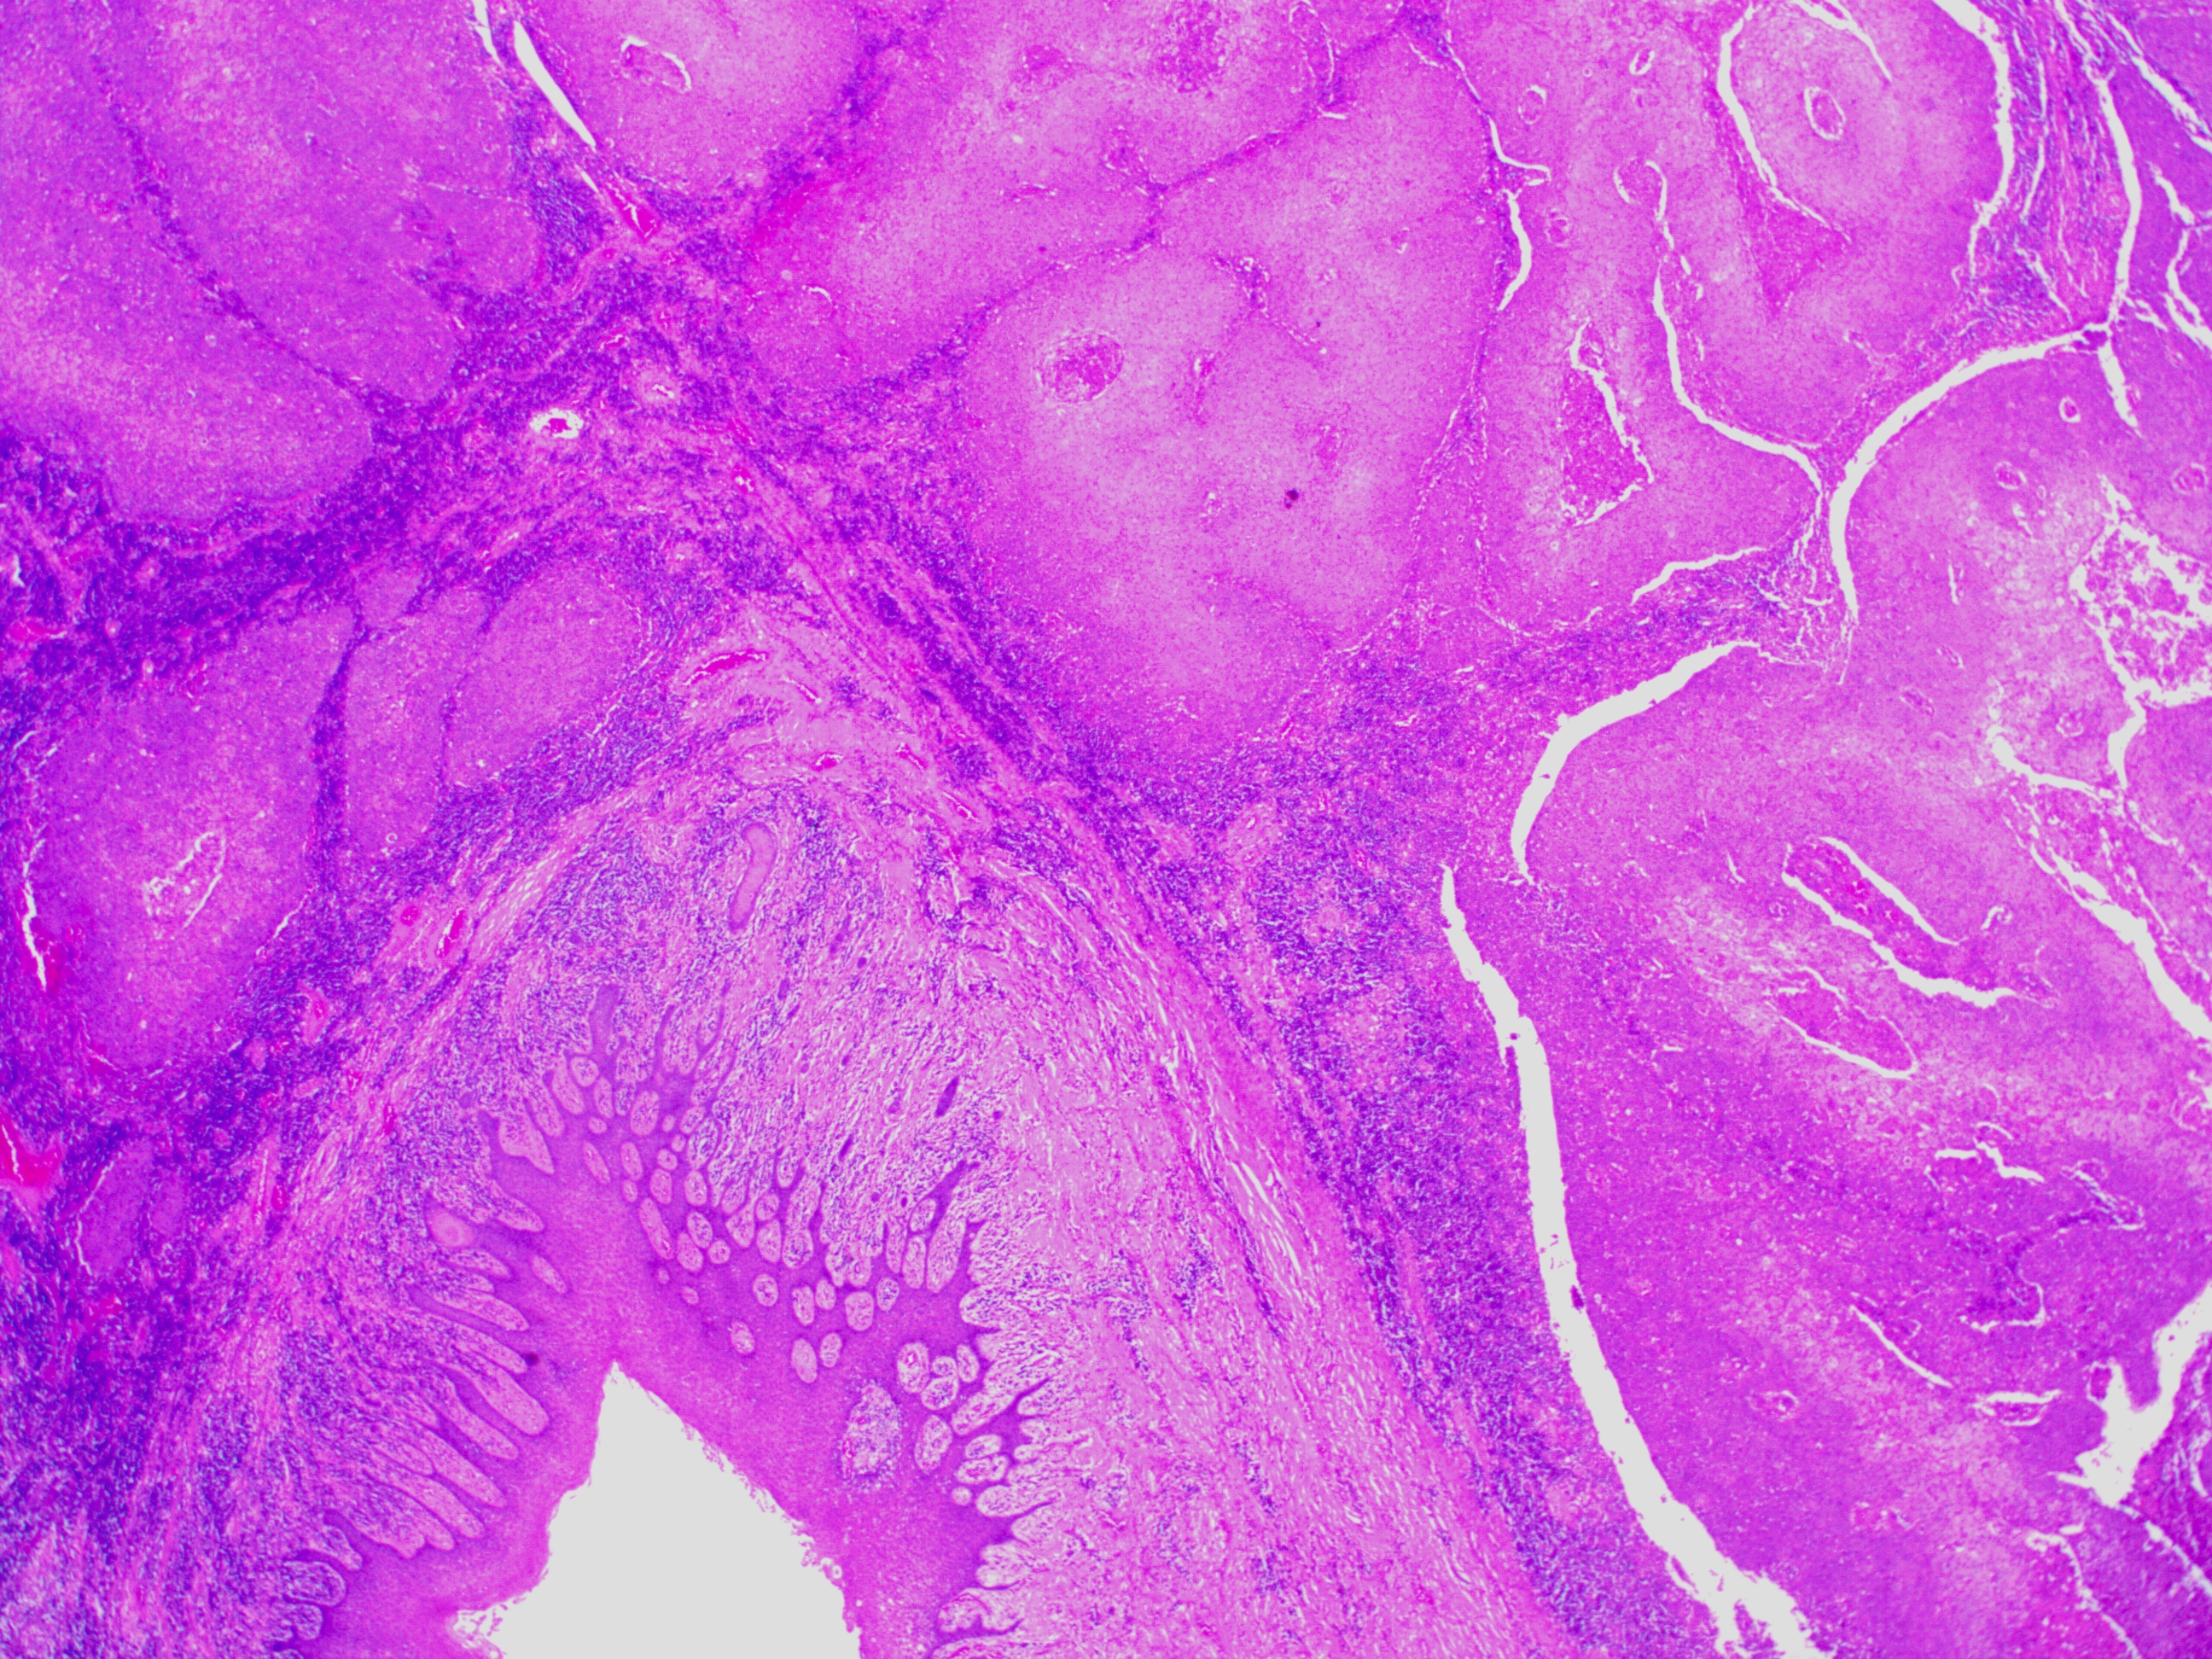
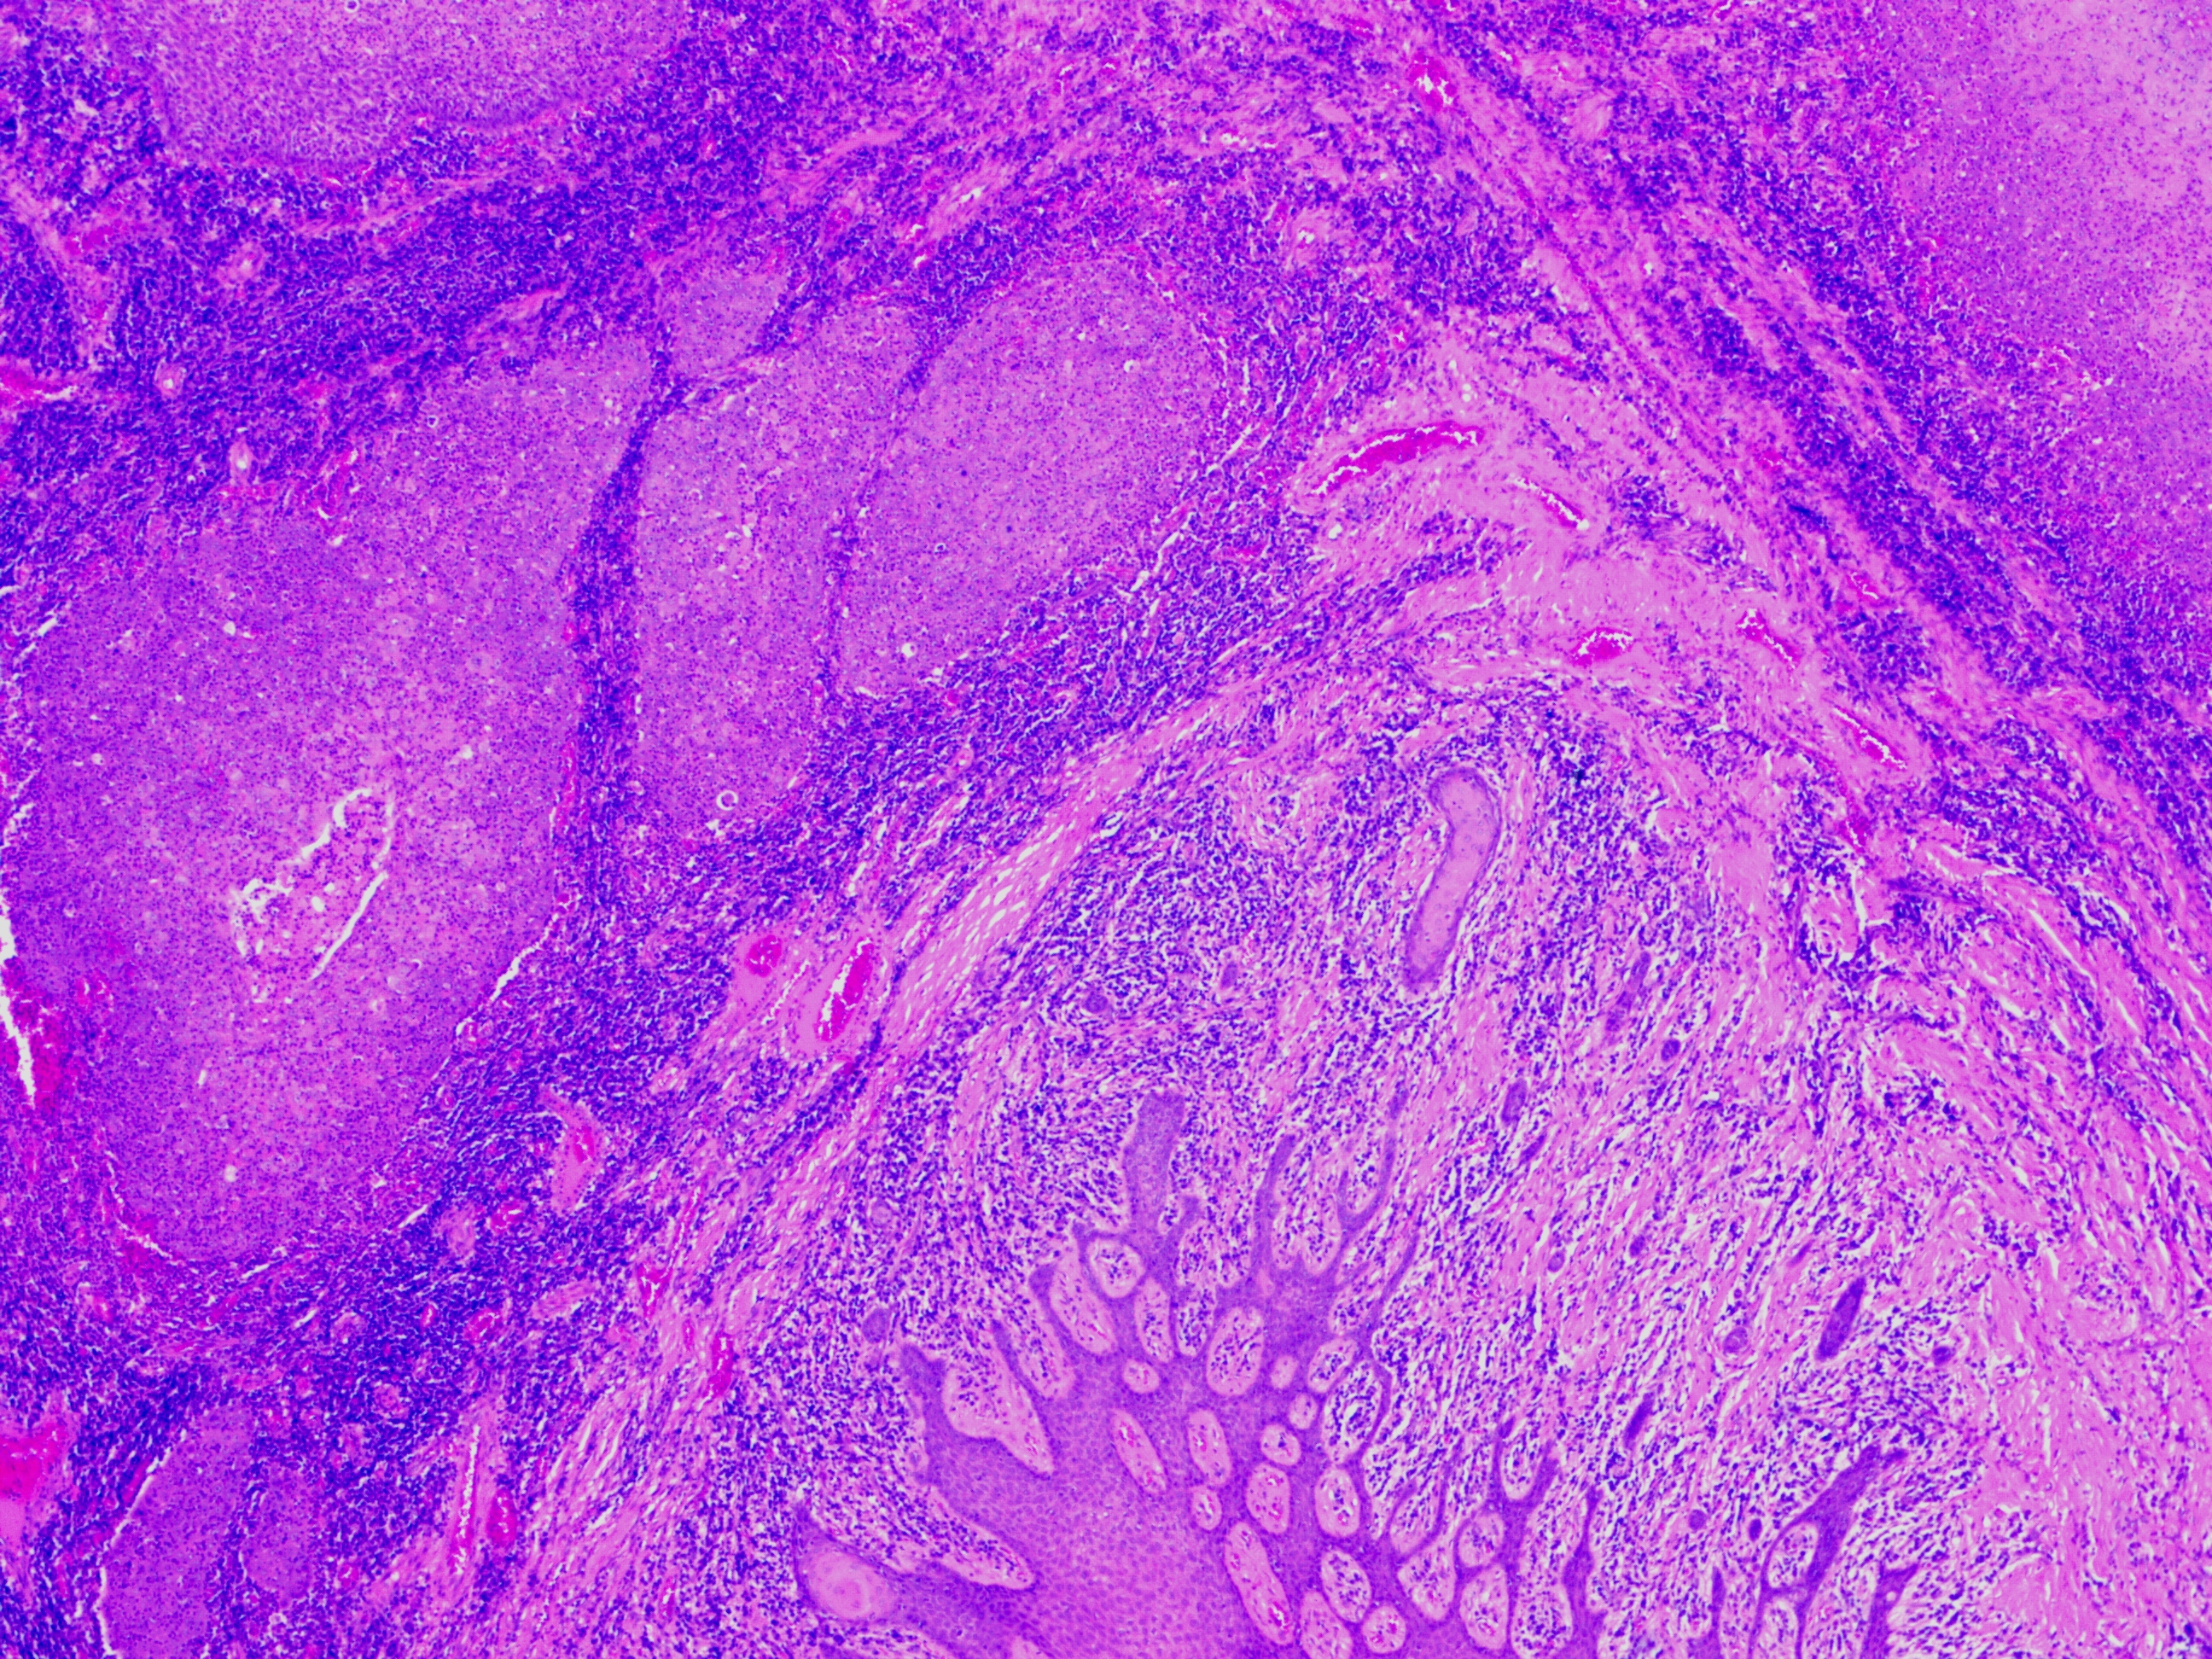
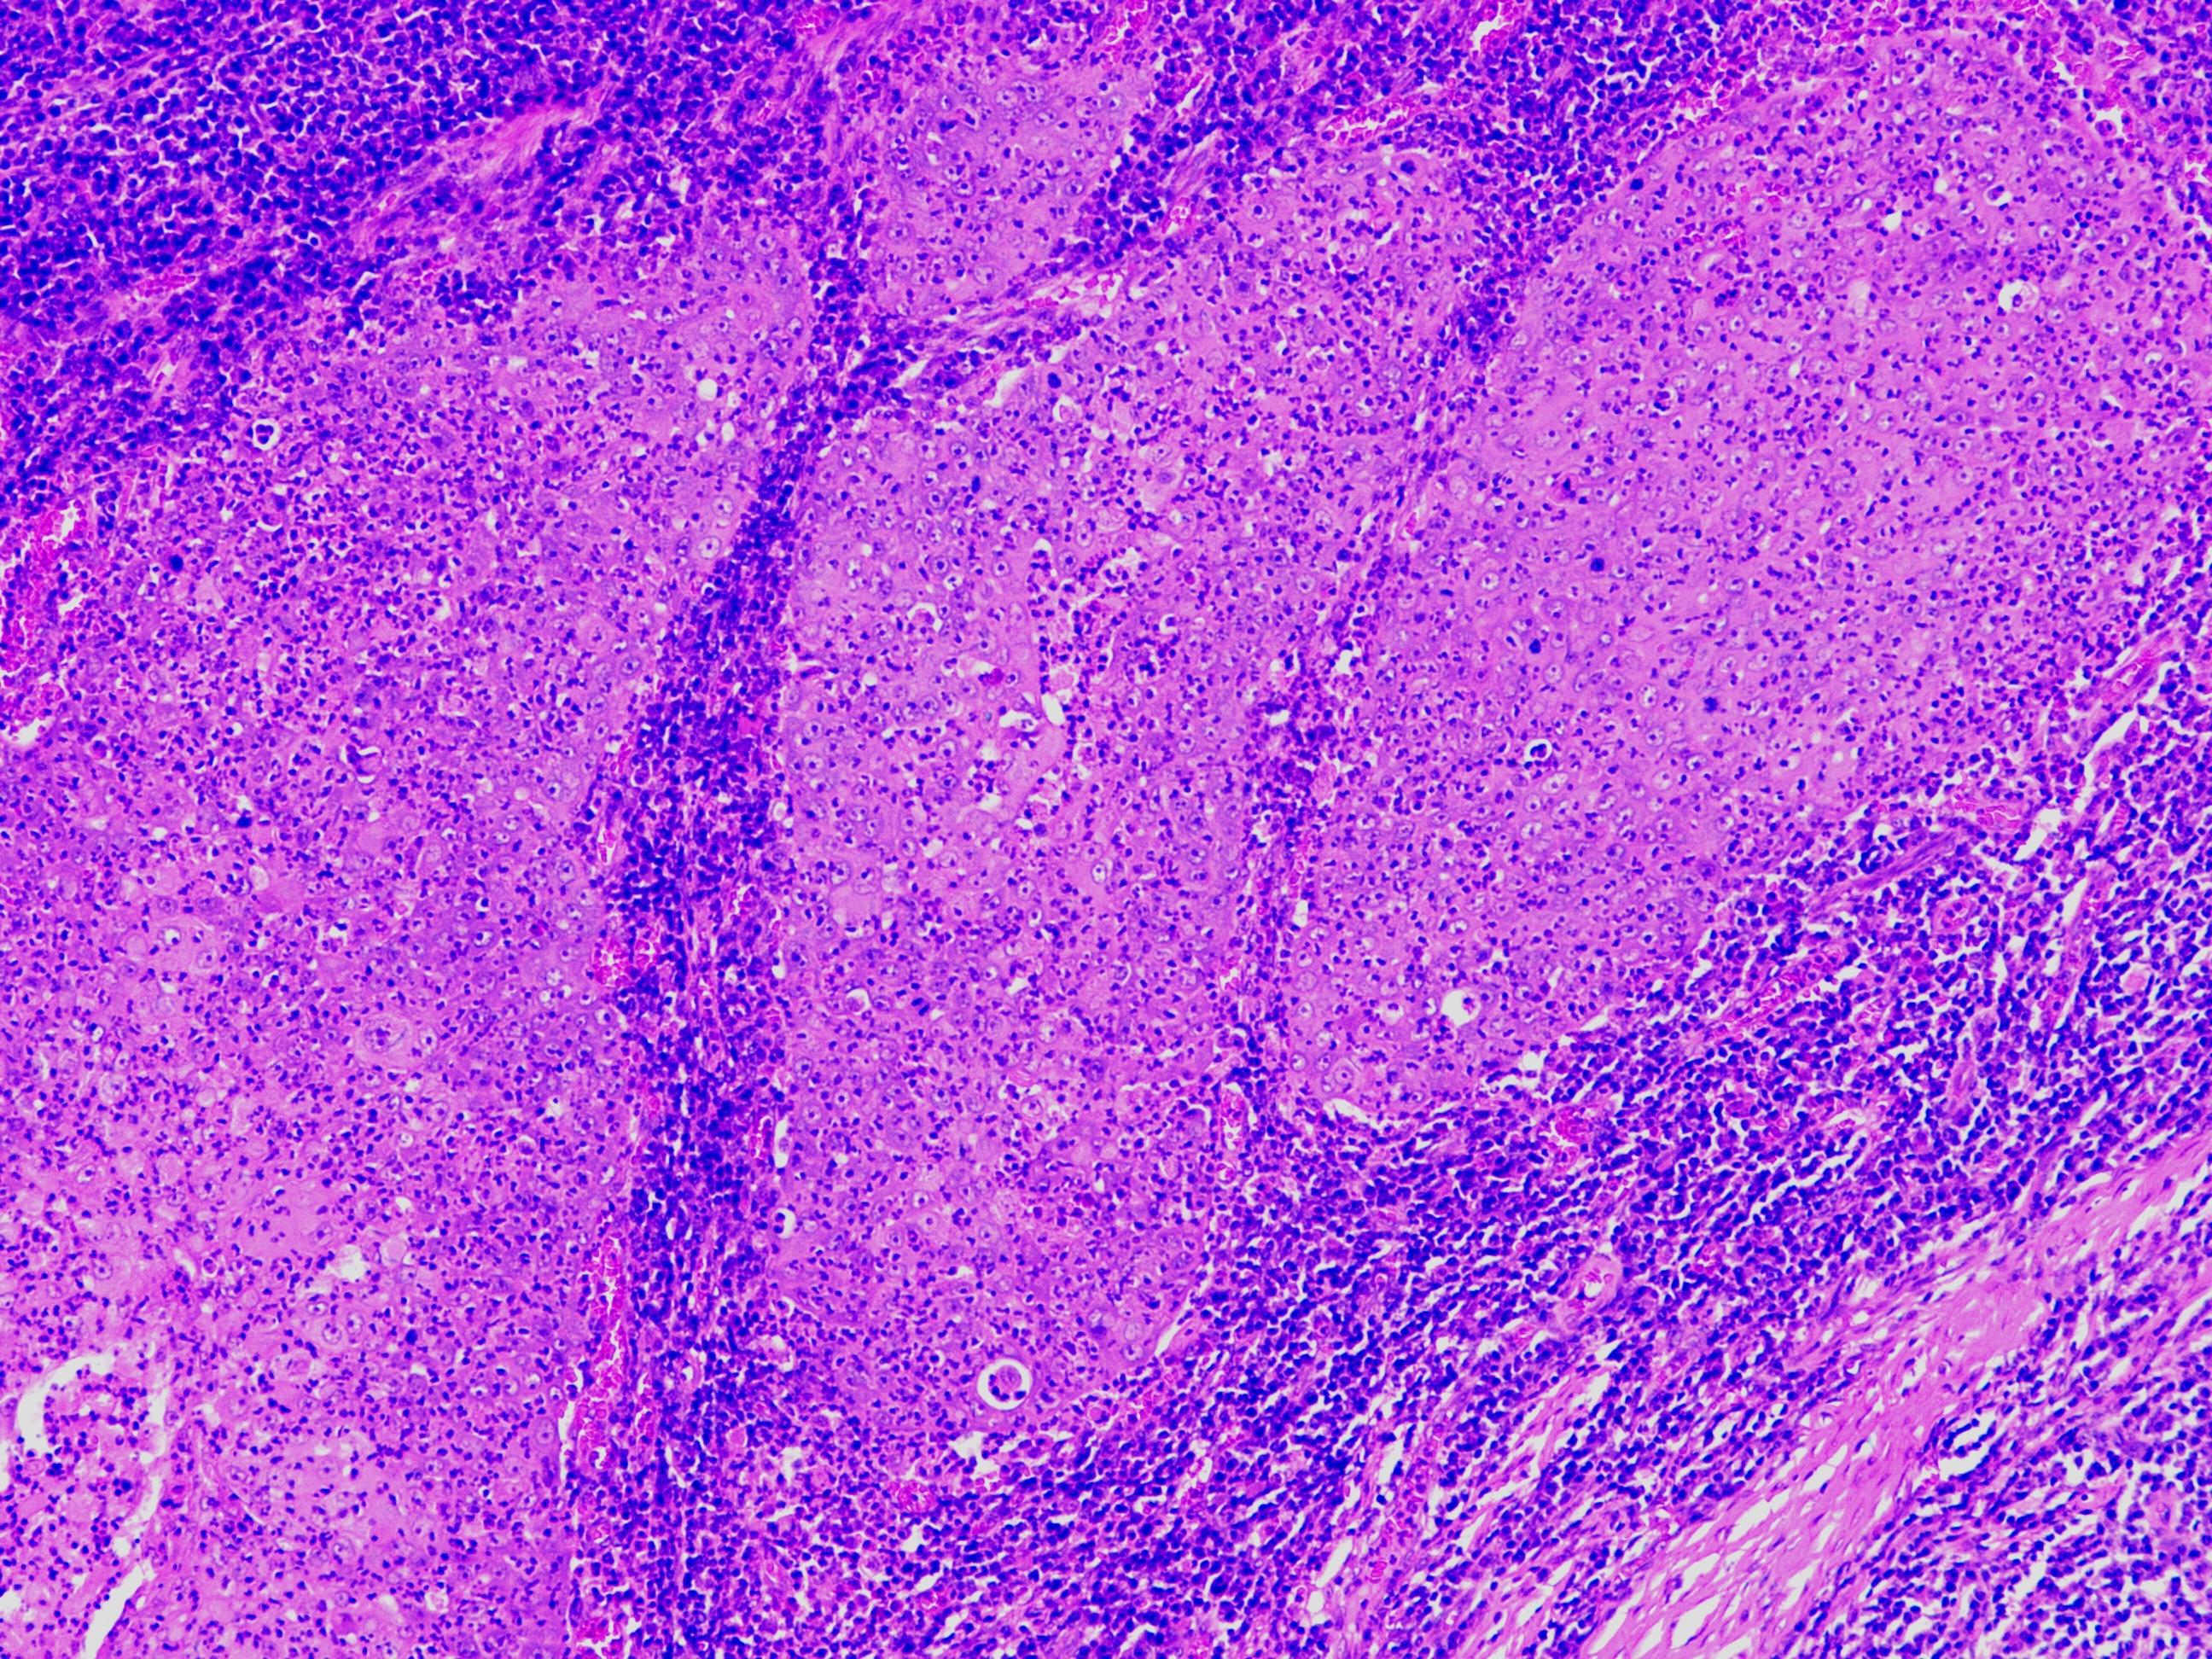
H&E-stained tissue from a patient who had surgery for a lesion of the gingiva or jaw. The photos show the lesion with objectives of 2×, 4× and 10×, in that order.
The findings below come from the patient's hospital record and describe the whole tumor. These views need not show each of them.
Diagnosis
Oral squamous cell carcinoma, well differentiated.
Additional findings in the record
No evidence of vascular invasion, perineural invasion or lymph node metastasis is recorded. The record gives the resection margin as negative.